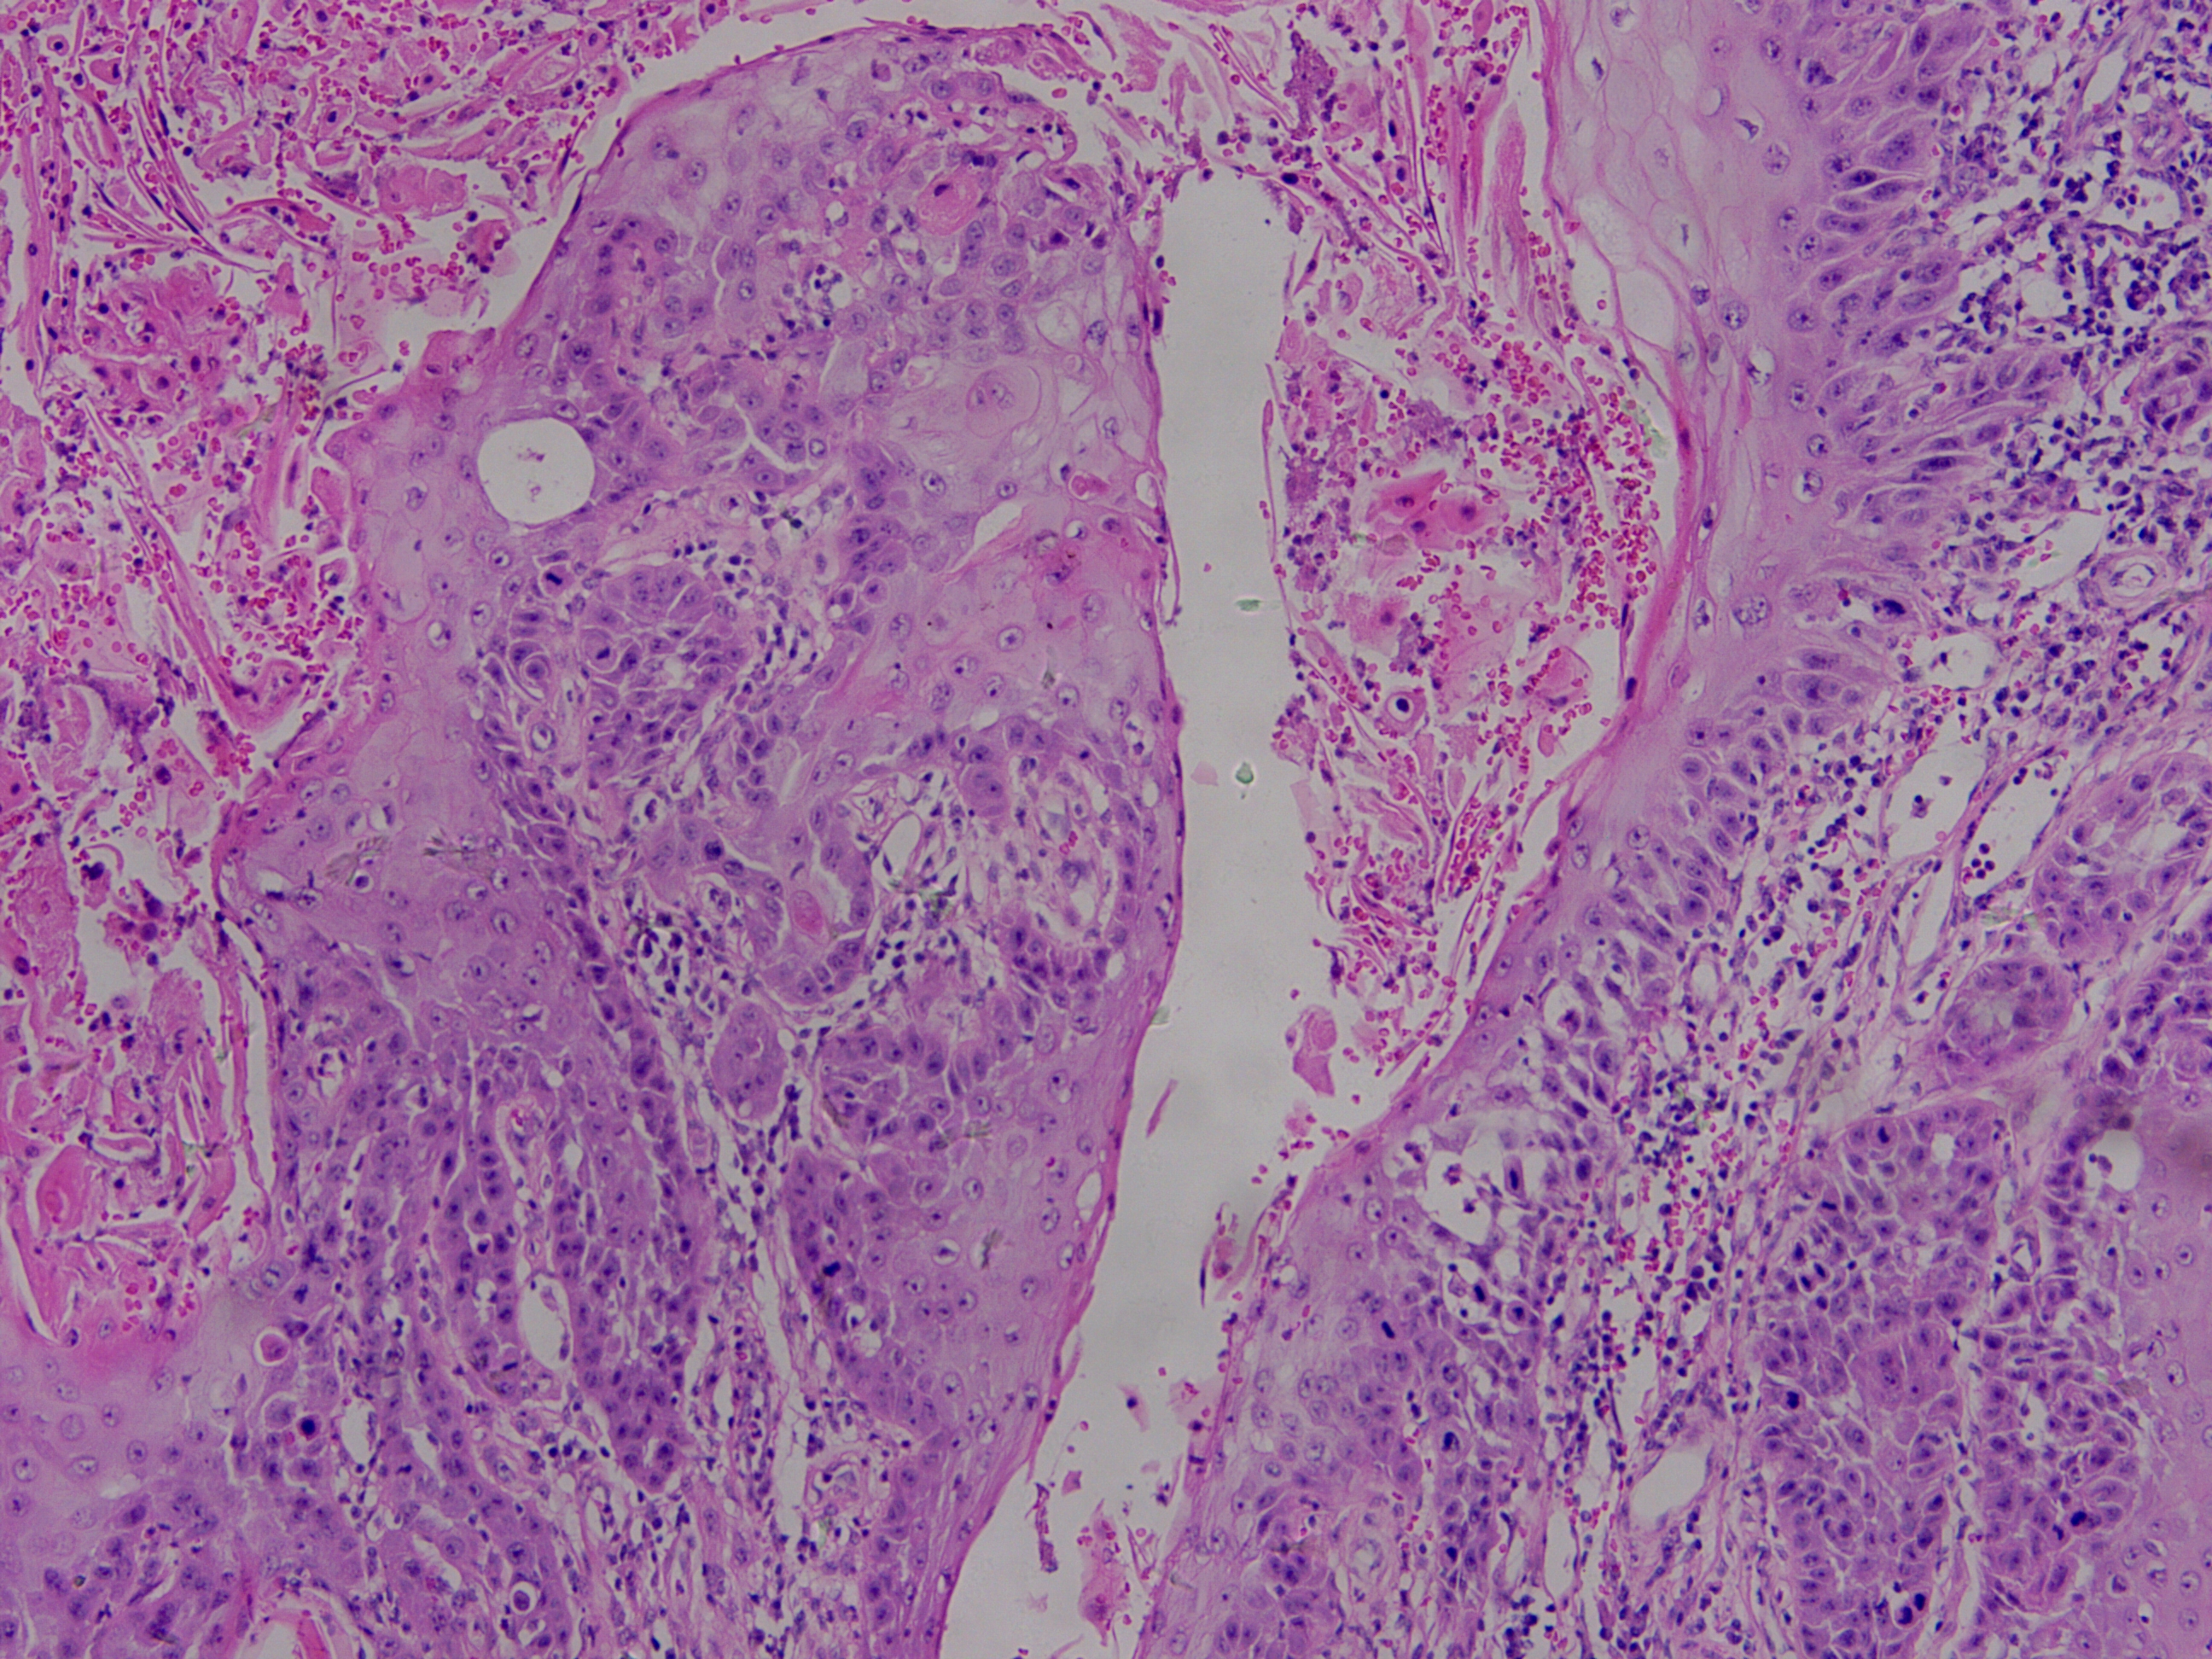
Figure 1. H&E, original magnification ×100.
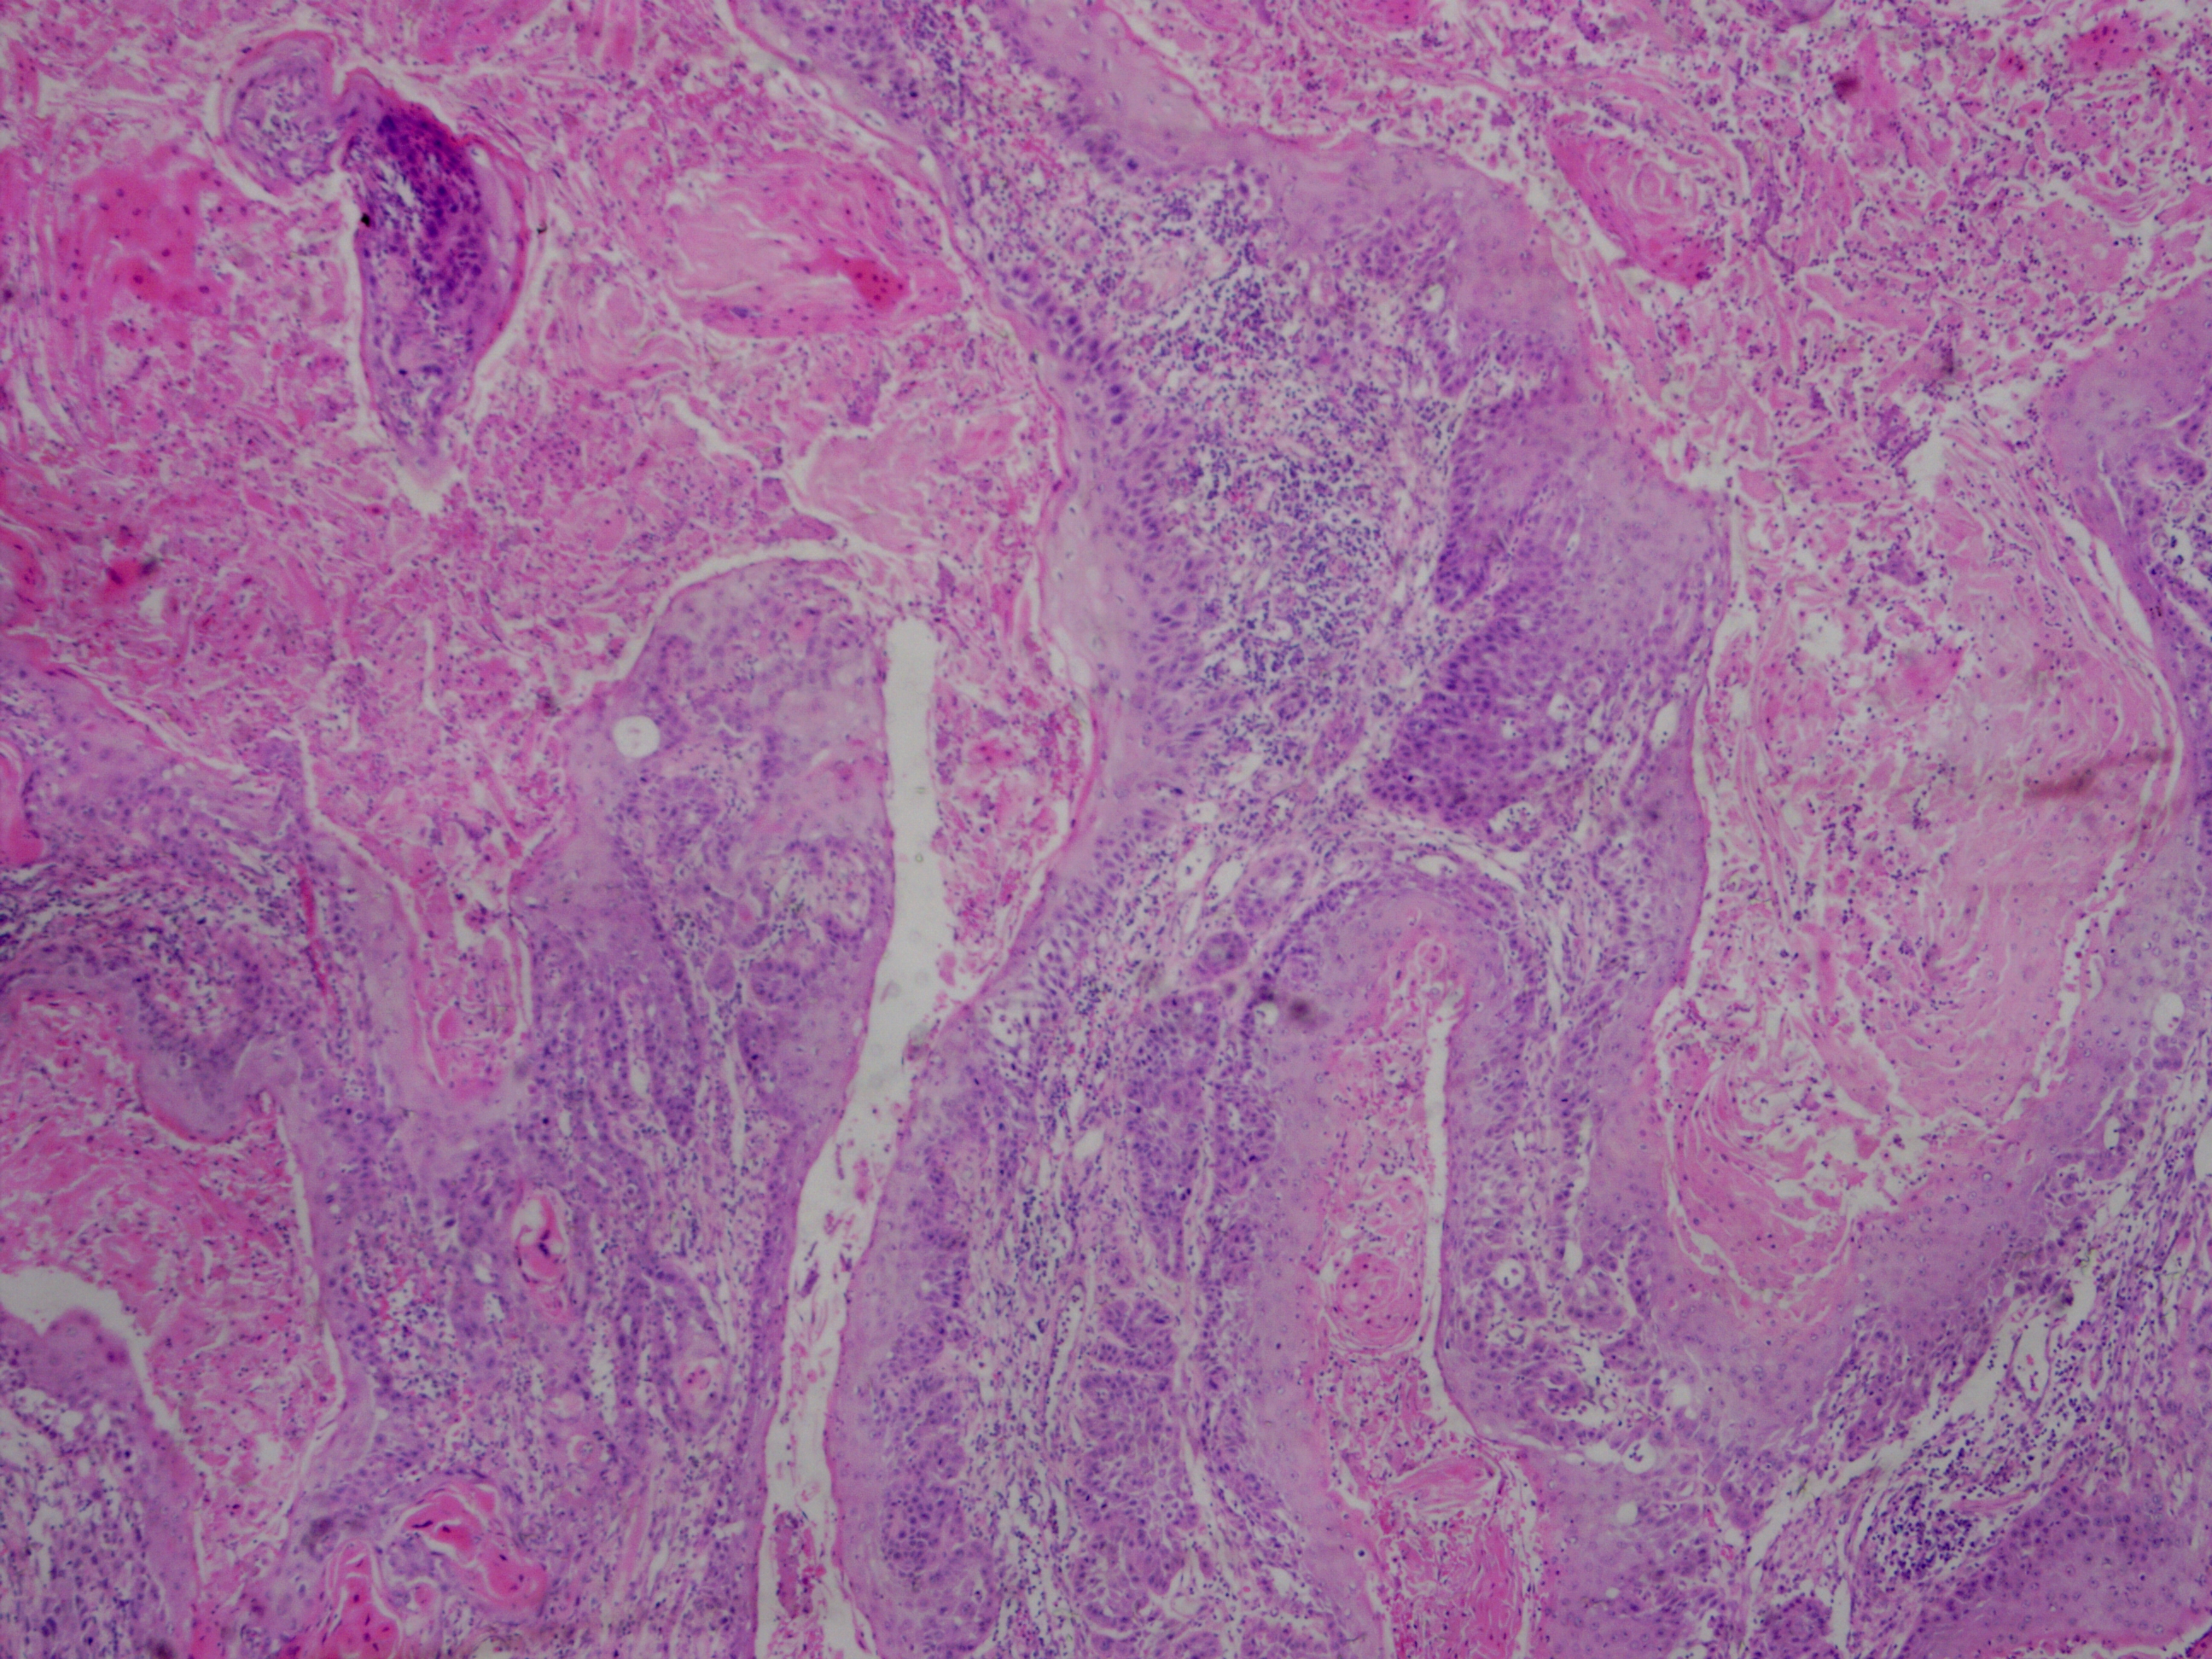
Figure 2. H&E, original magnification ×40.
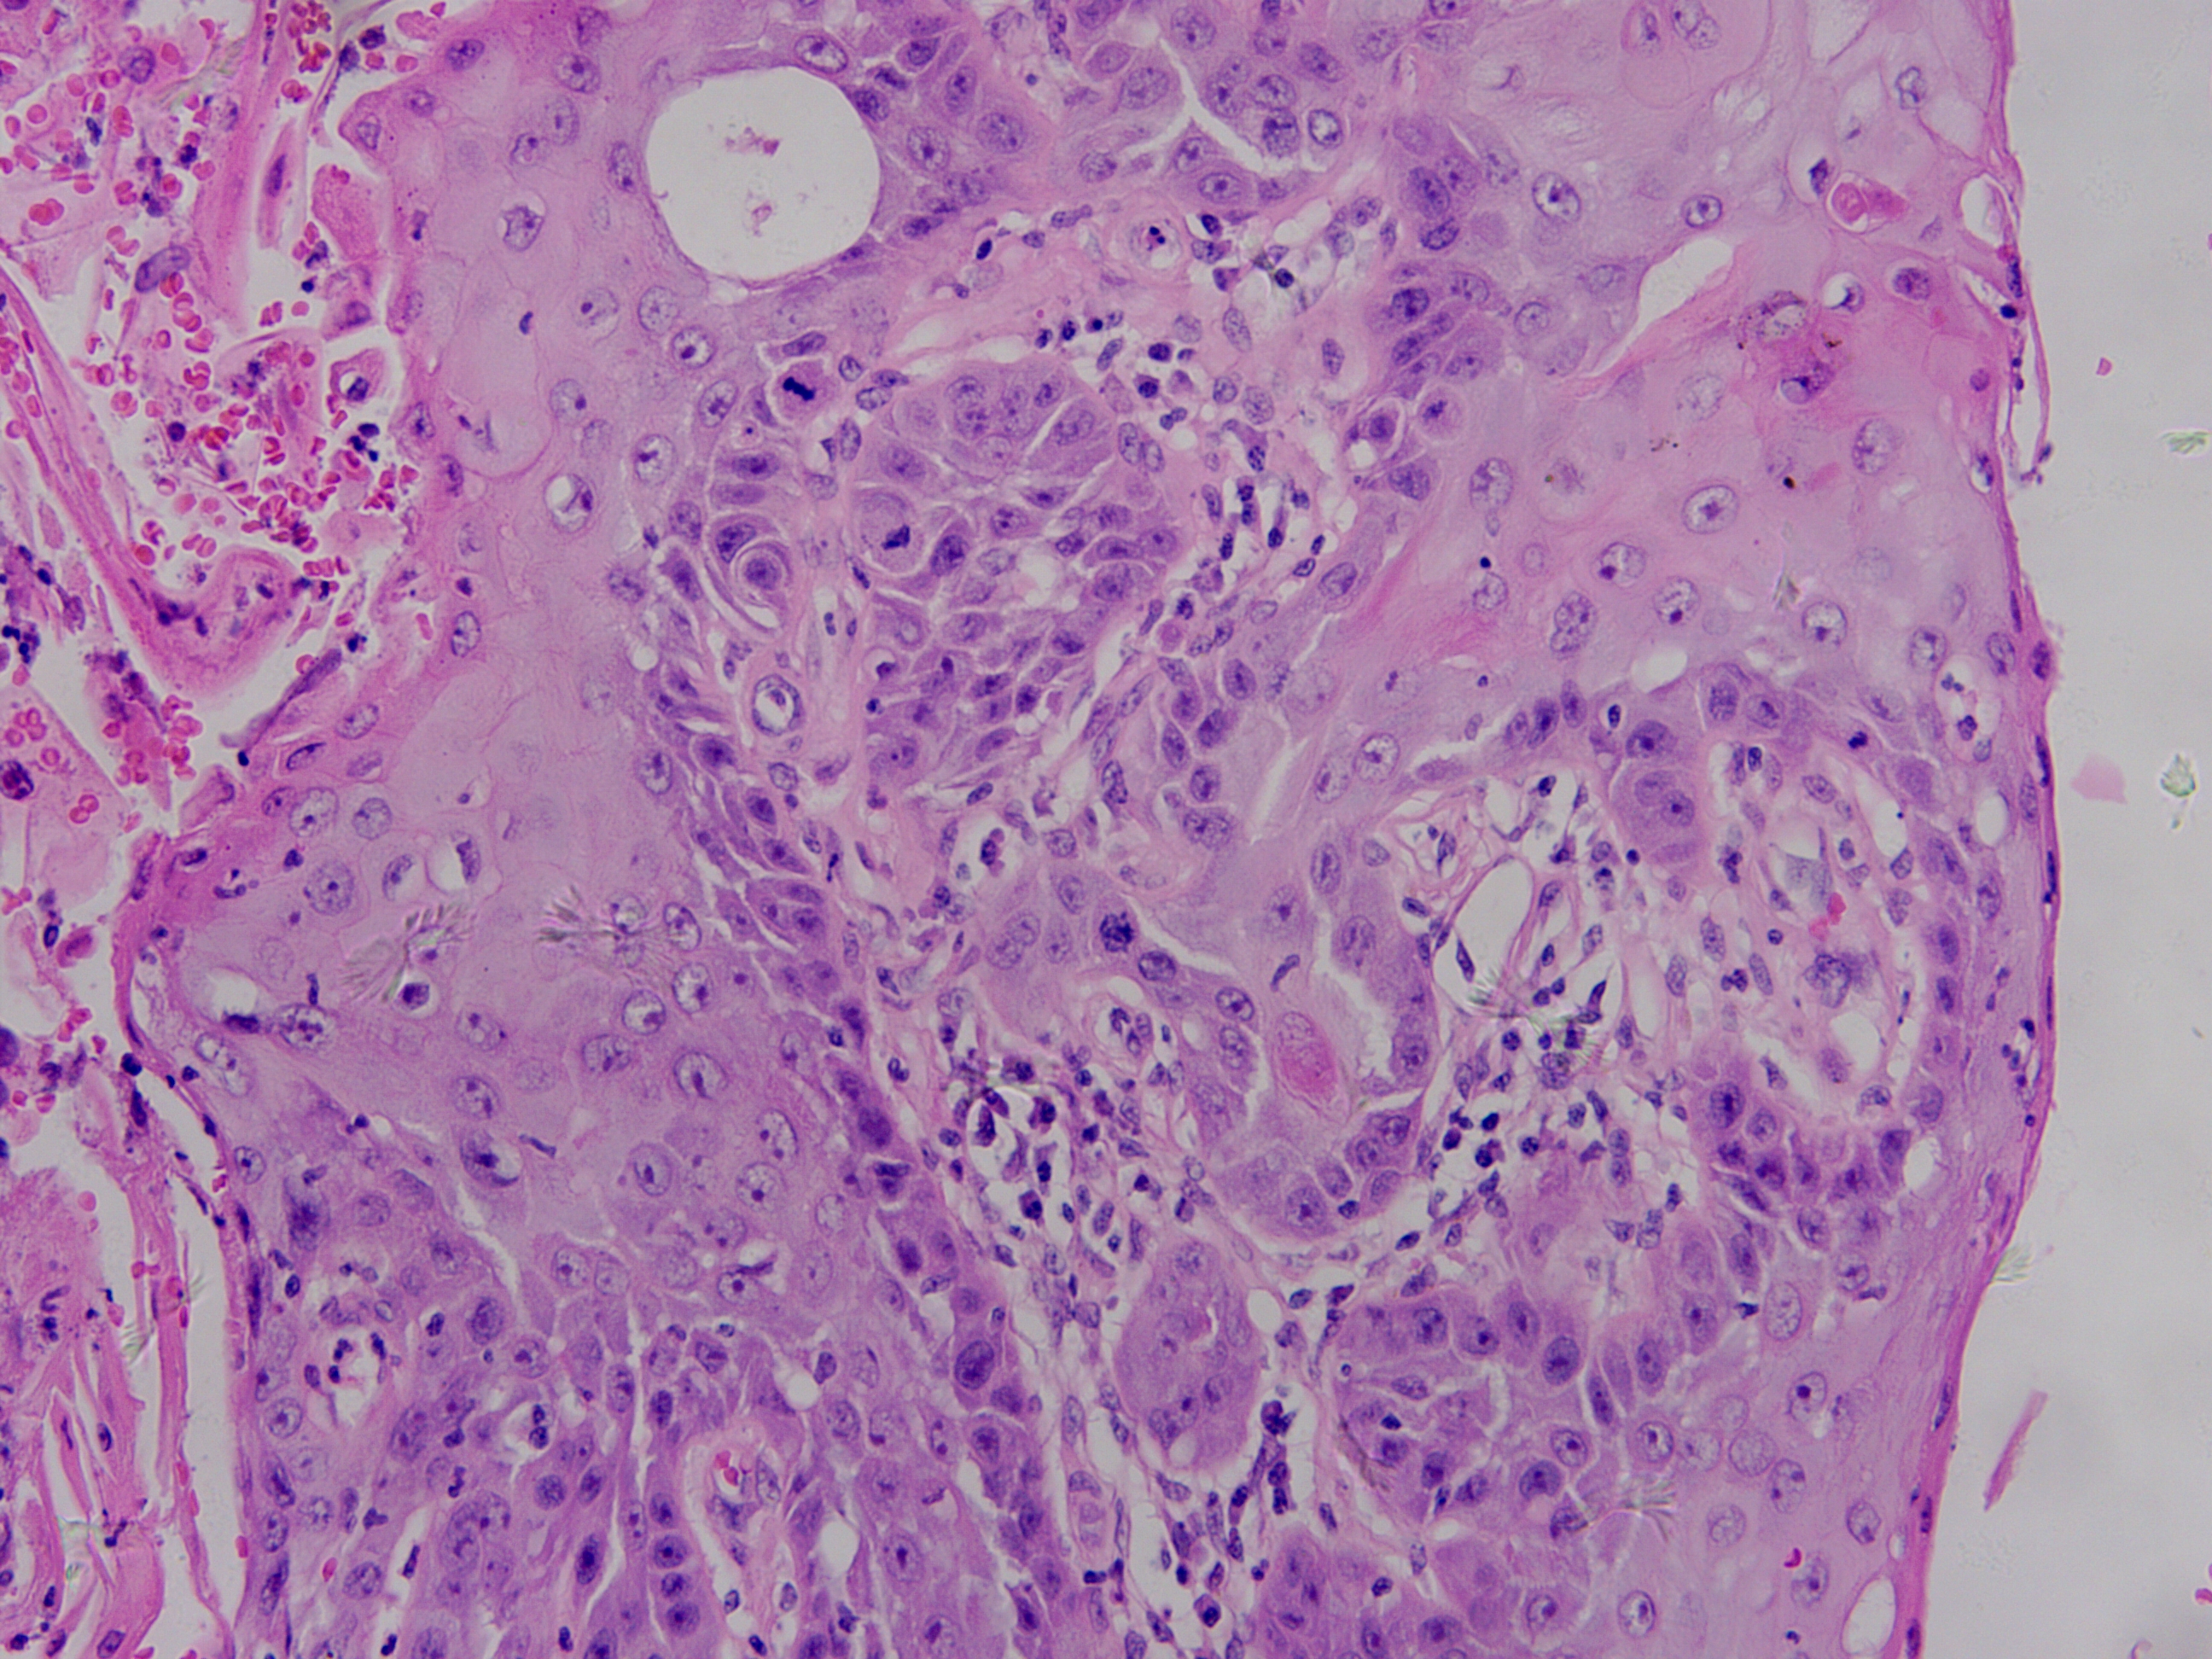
Figure 3. H&E, original magnification ×200.
Three views of one area: a lesion removed from the tongue, stained with H&E, showing the central part of the tumor.
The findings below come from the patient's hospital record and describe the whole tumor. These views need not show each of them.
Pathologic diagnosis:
Squamous cell carcinoma (SCC), well differentiated.
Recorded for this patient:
The patient's record lists metastasis to head and neck lymph nodes. There is no record of perineural invasion (PNI) or intravascular tumor emboli. The surgical margin was negative.